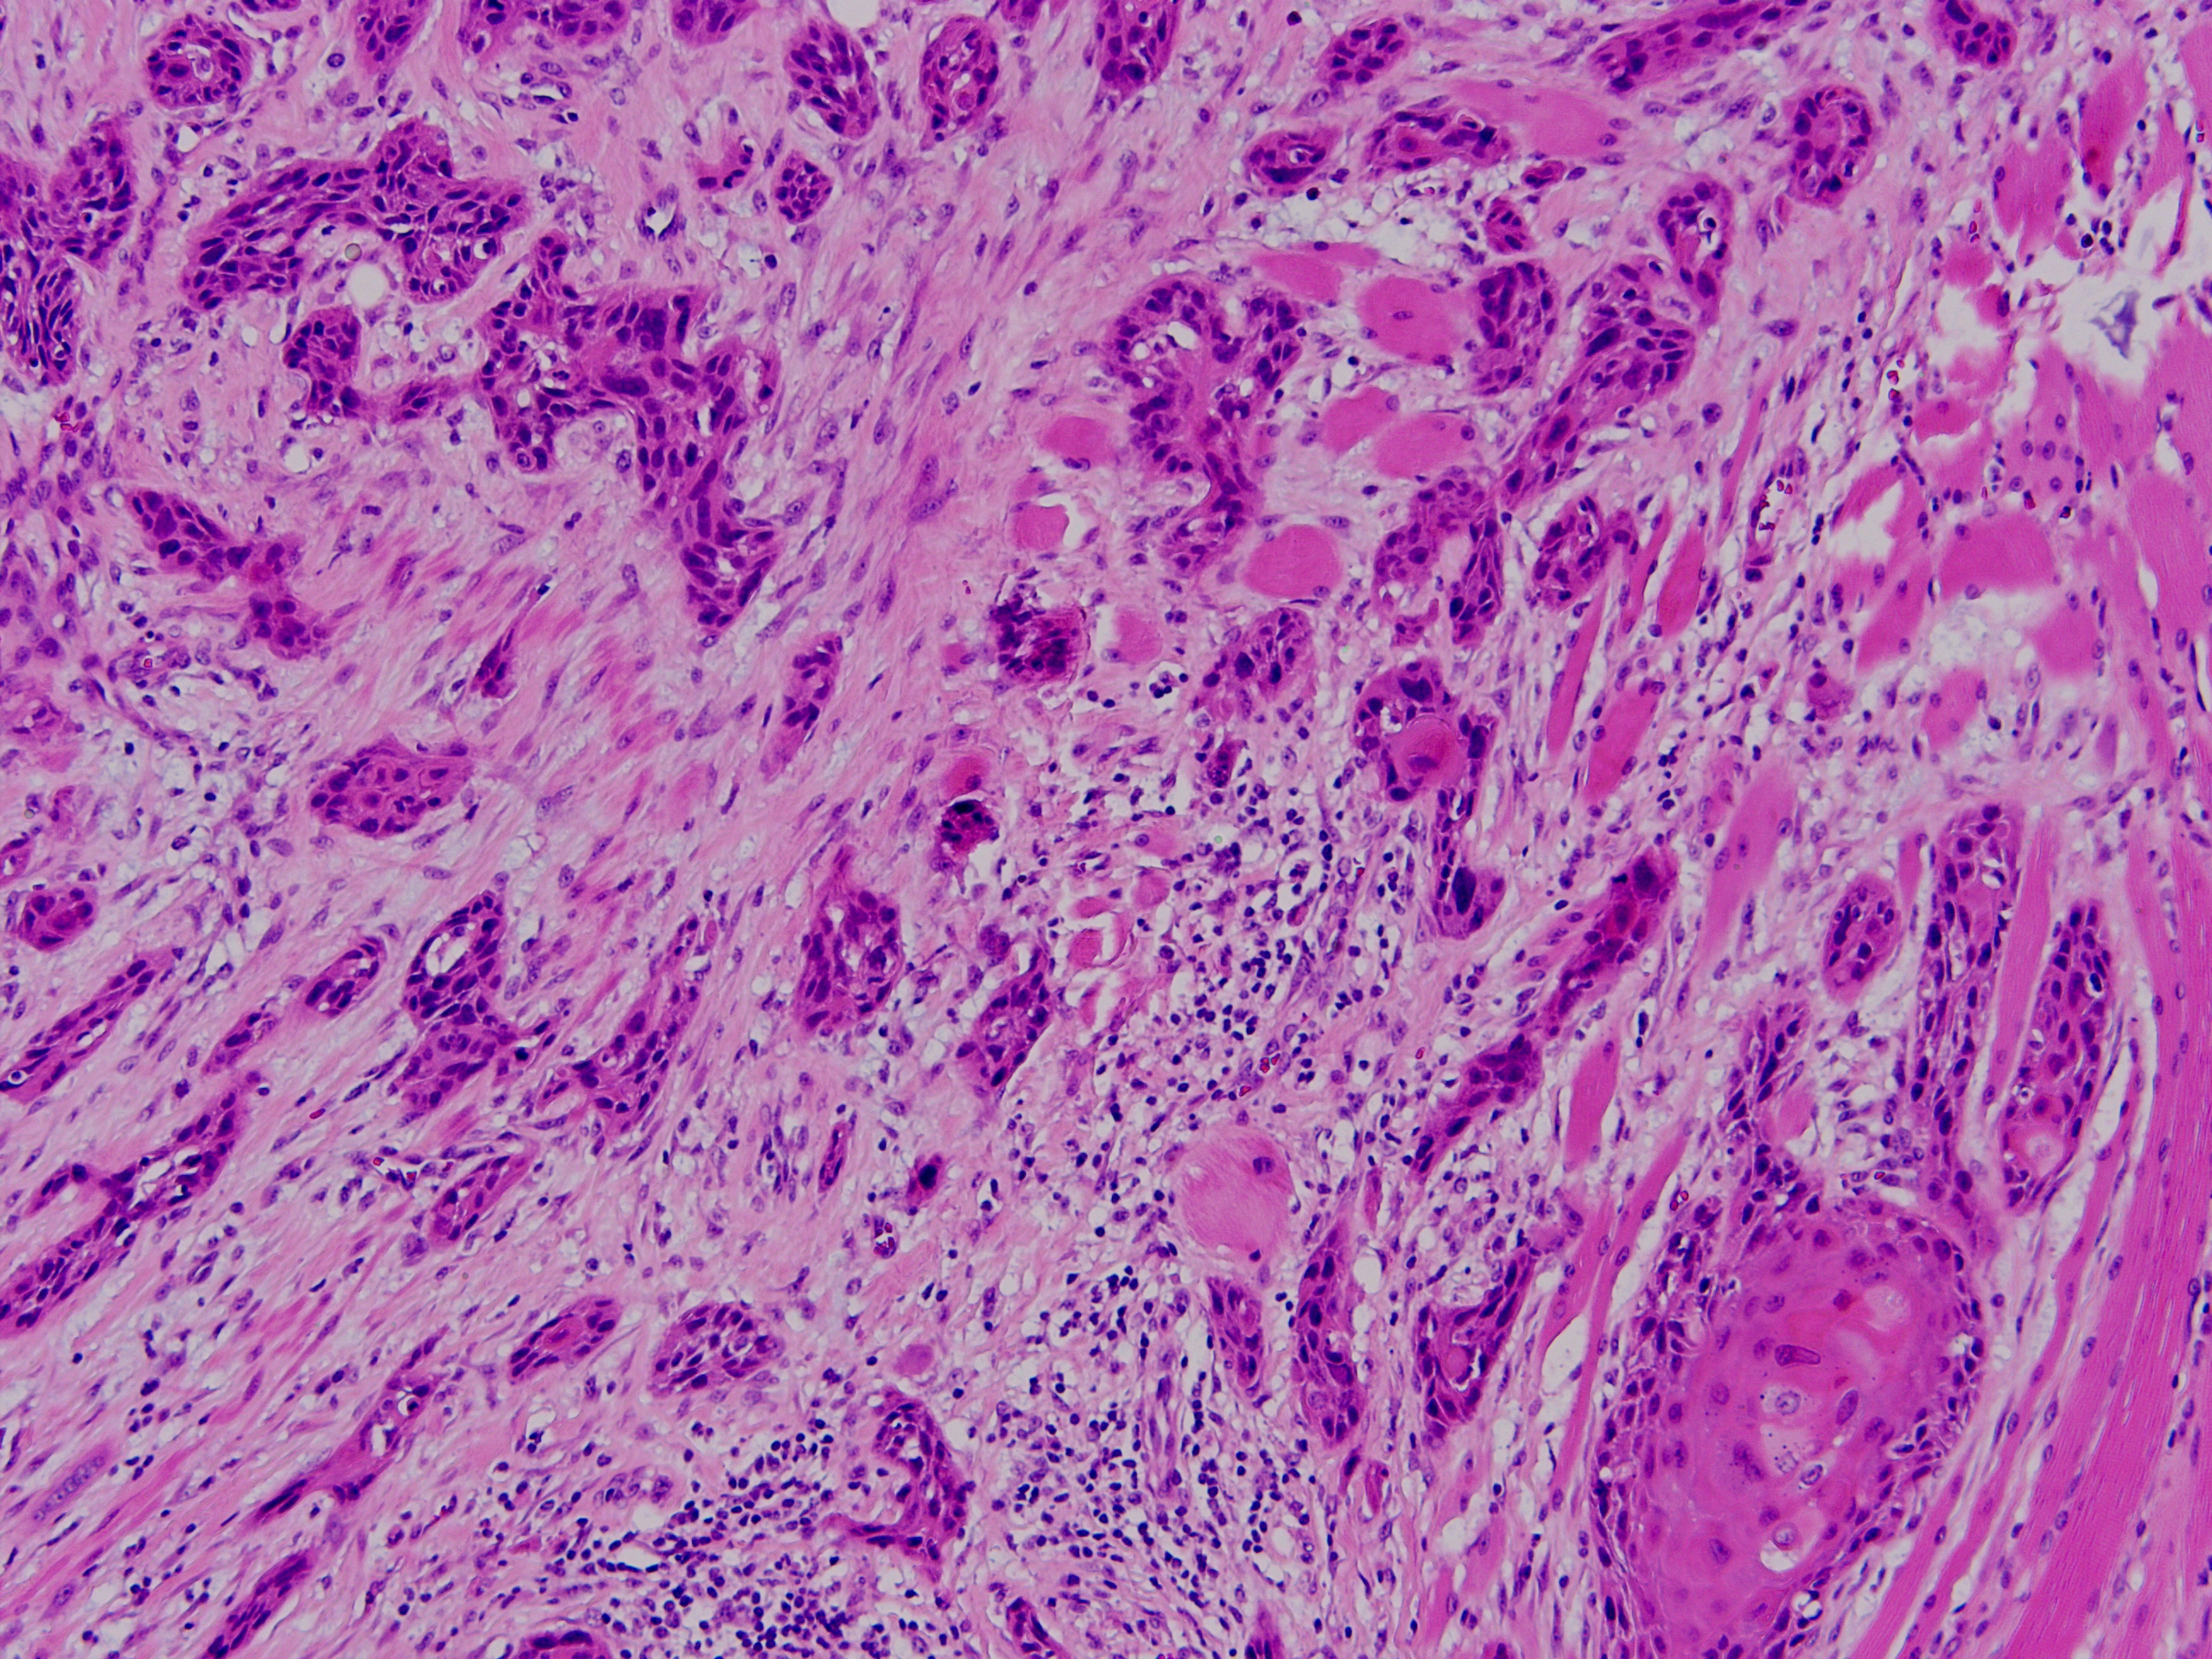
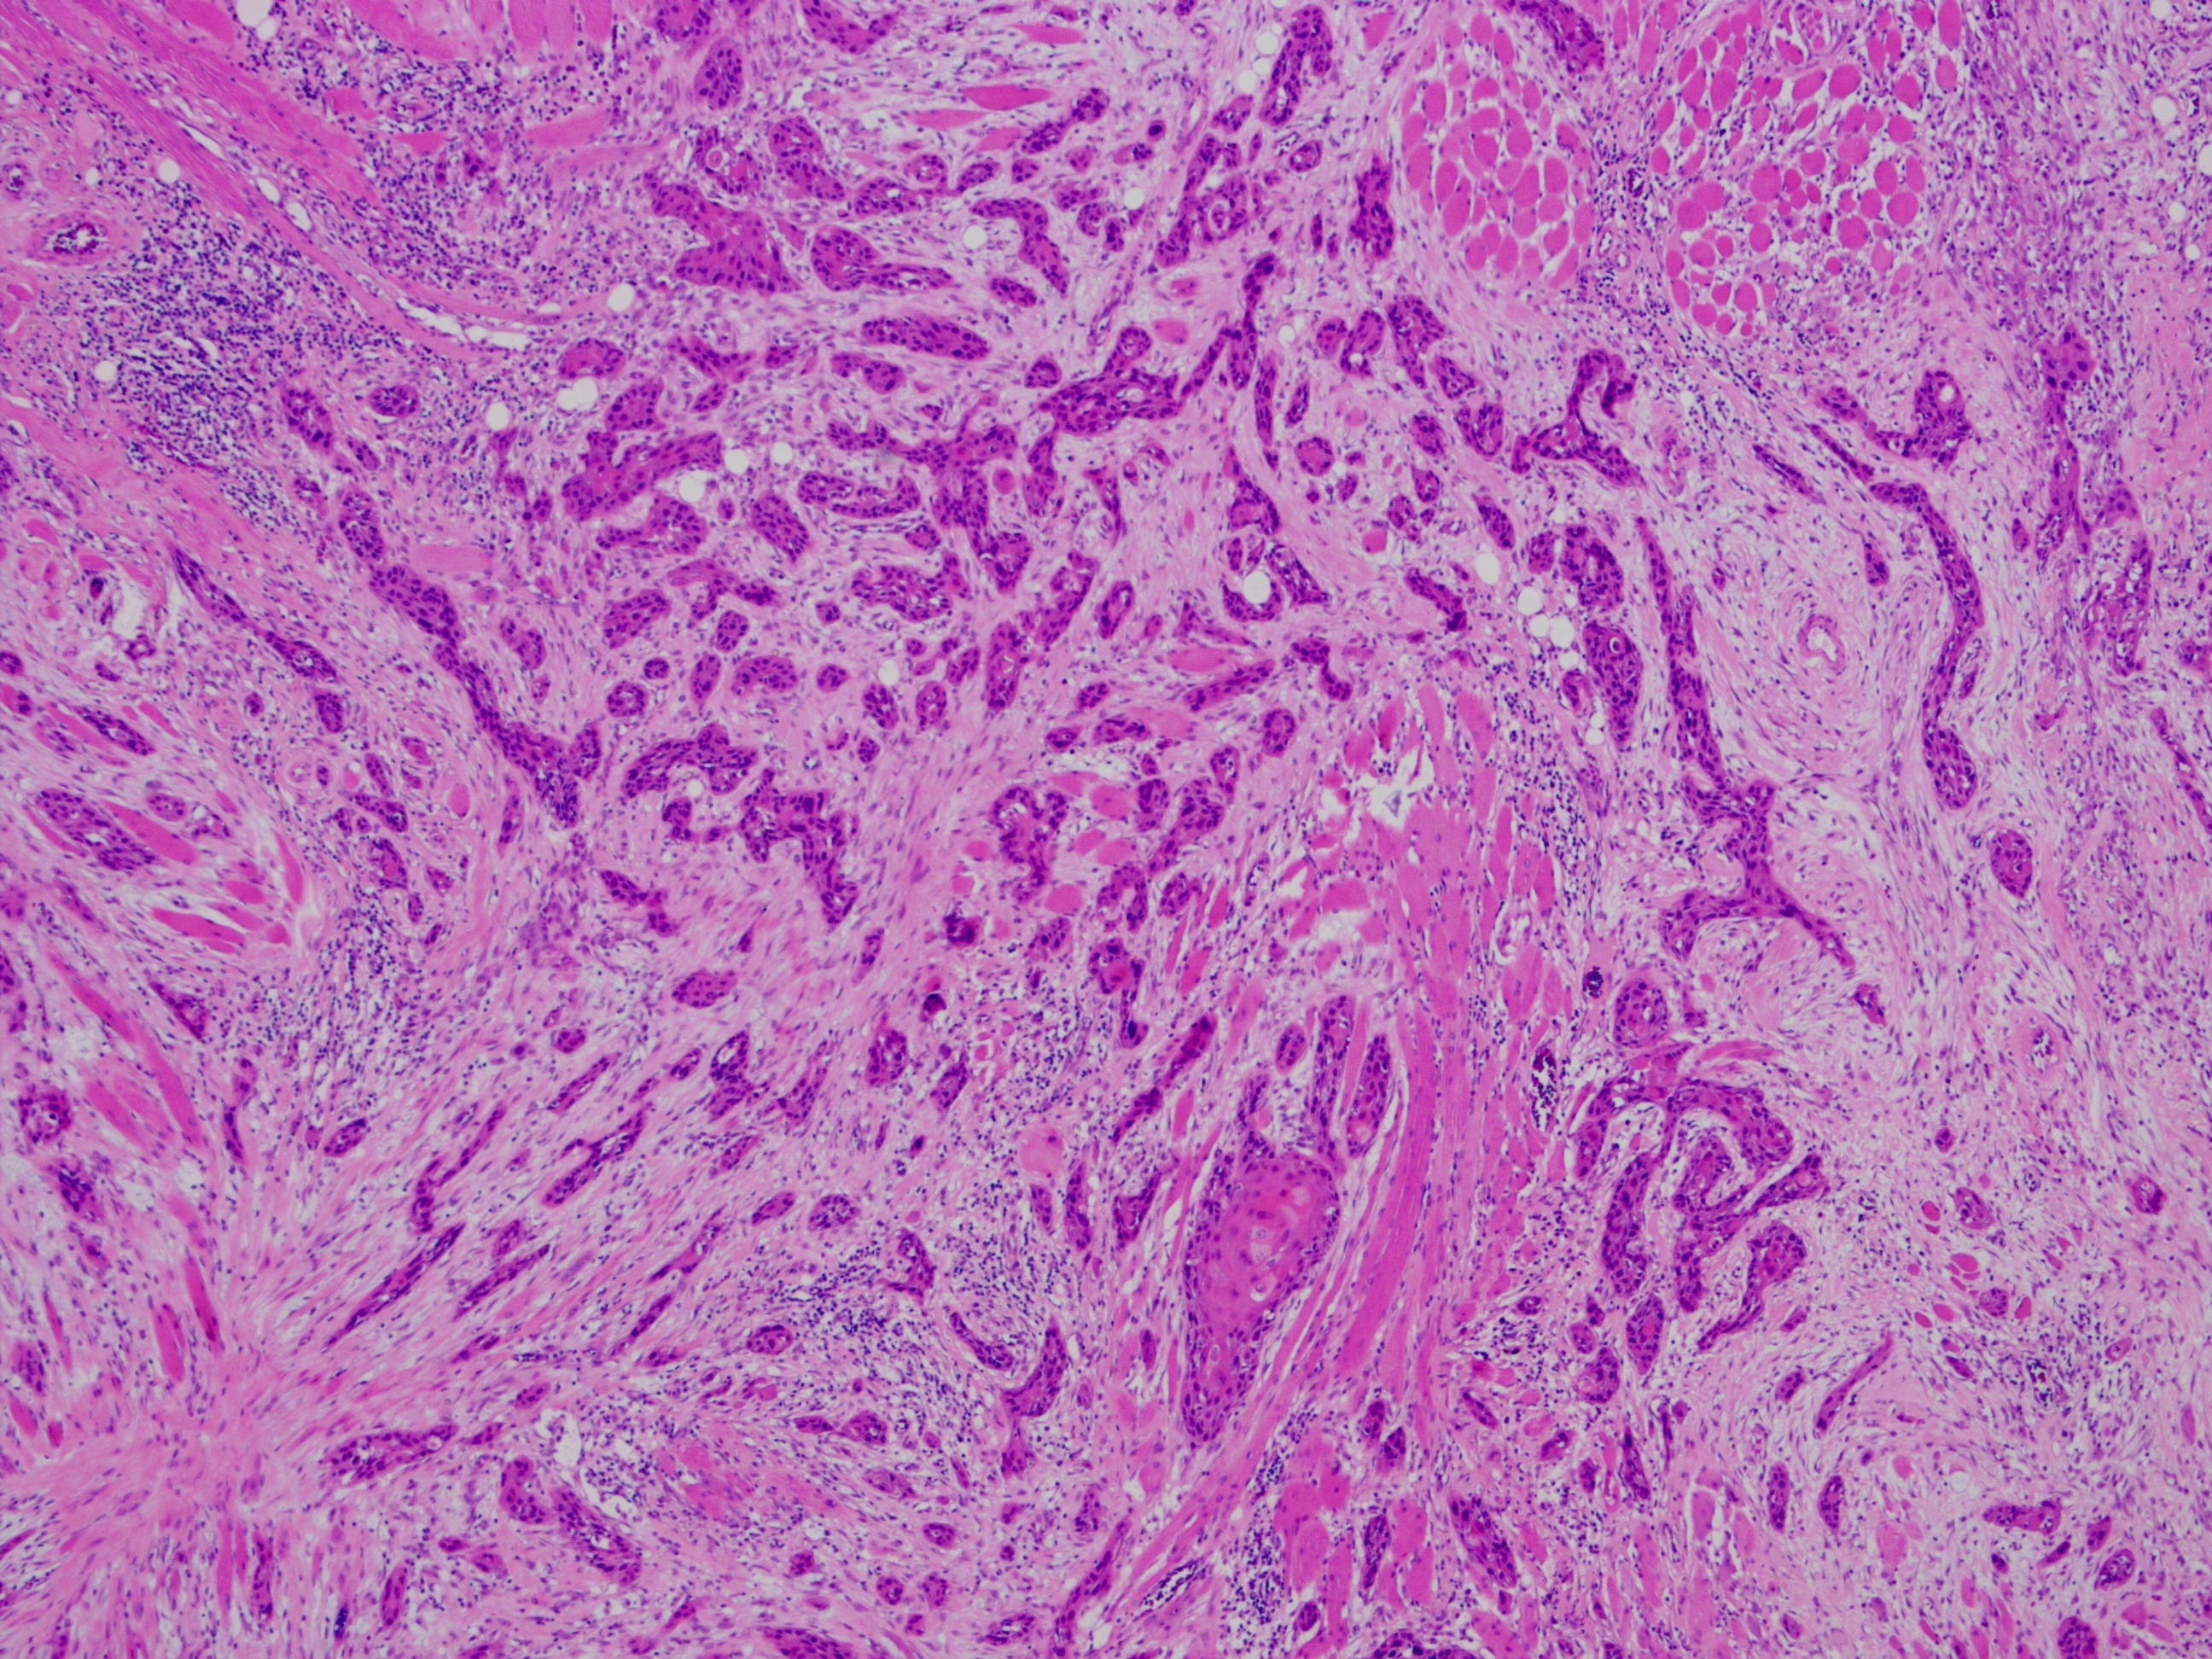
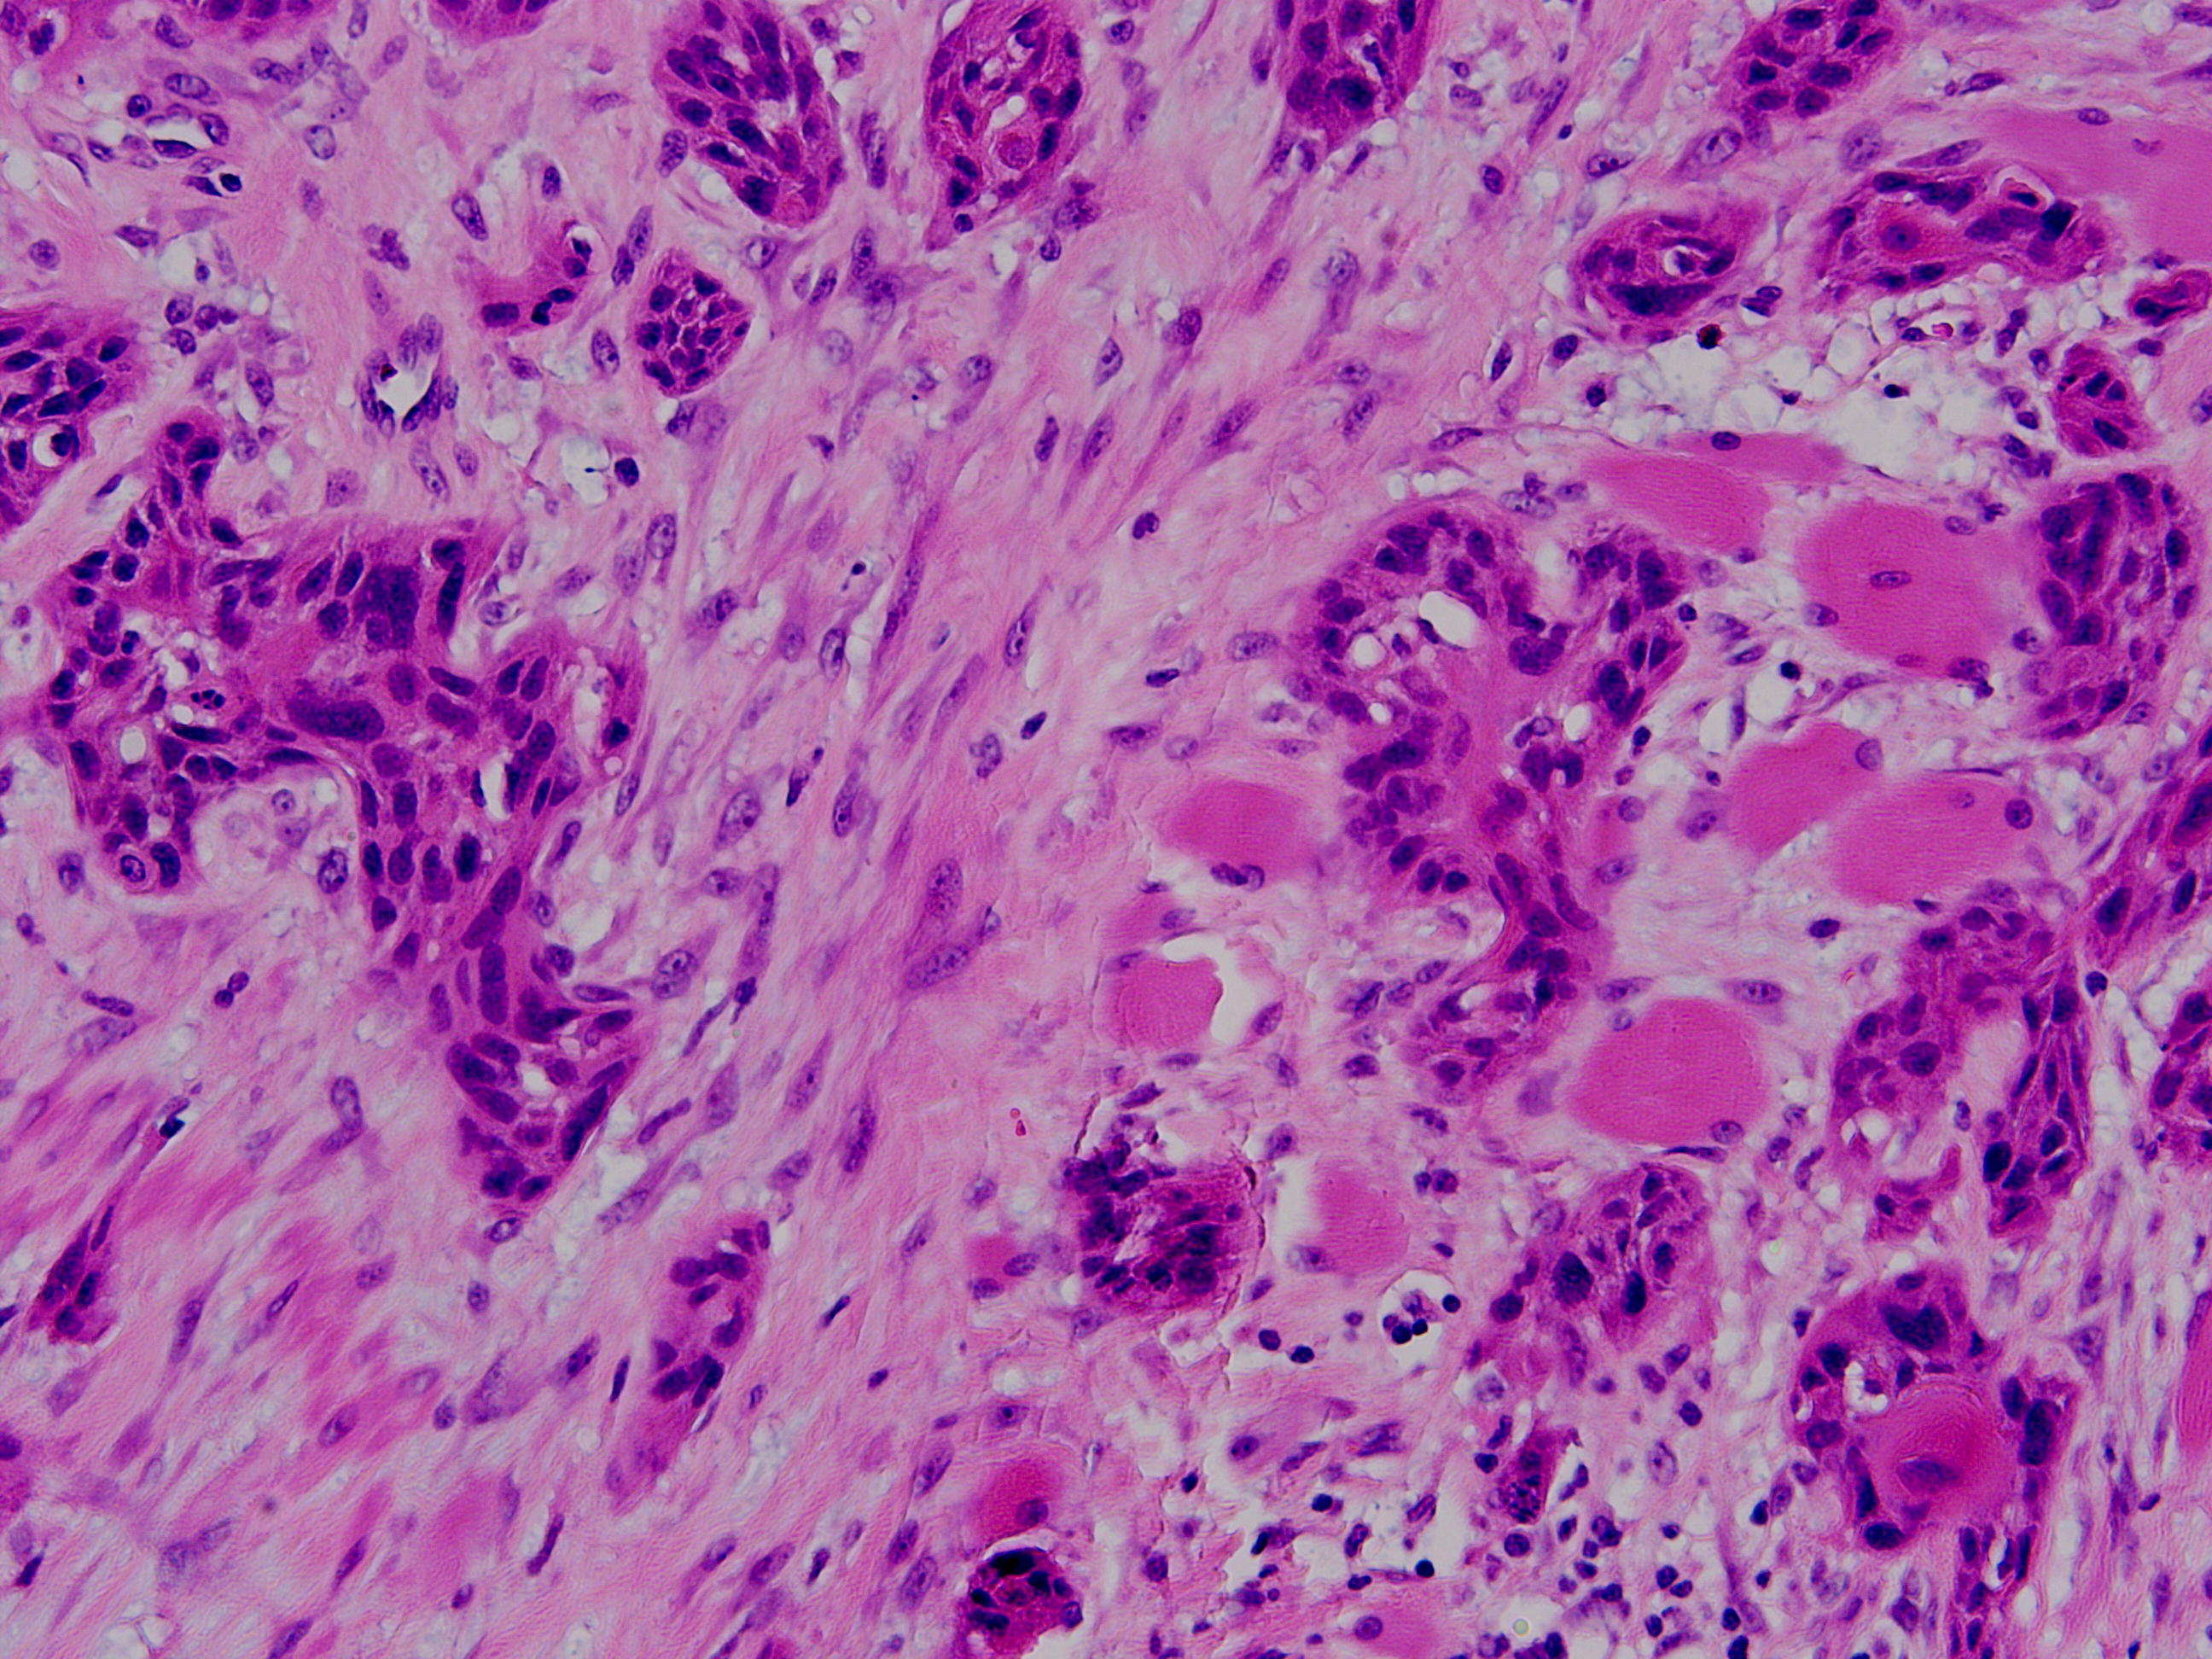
Histology of a lesion of the tongue (H&E). The pathologist photographed the center of the lesion at total magnifications of 100×, 40× and 200×, in that order.
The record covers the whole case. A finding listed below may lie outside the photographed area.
The recorded diagnosis is moderately differentiated squamous cell carcinoma of the tongue. The record does not list perineural invasion (PNI), vascular invasion or lymph node metastasis. The record gives the surgical margin as clear of tumor.